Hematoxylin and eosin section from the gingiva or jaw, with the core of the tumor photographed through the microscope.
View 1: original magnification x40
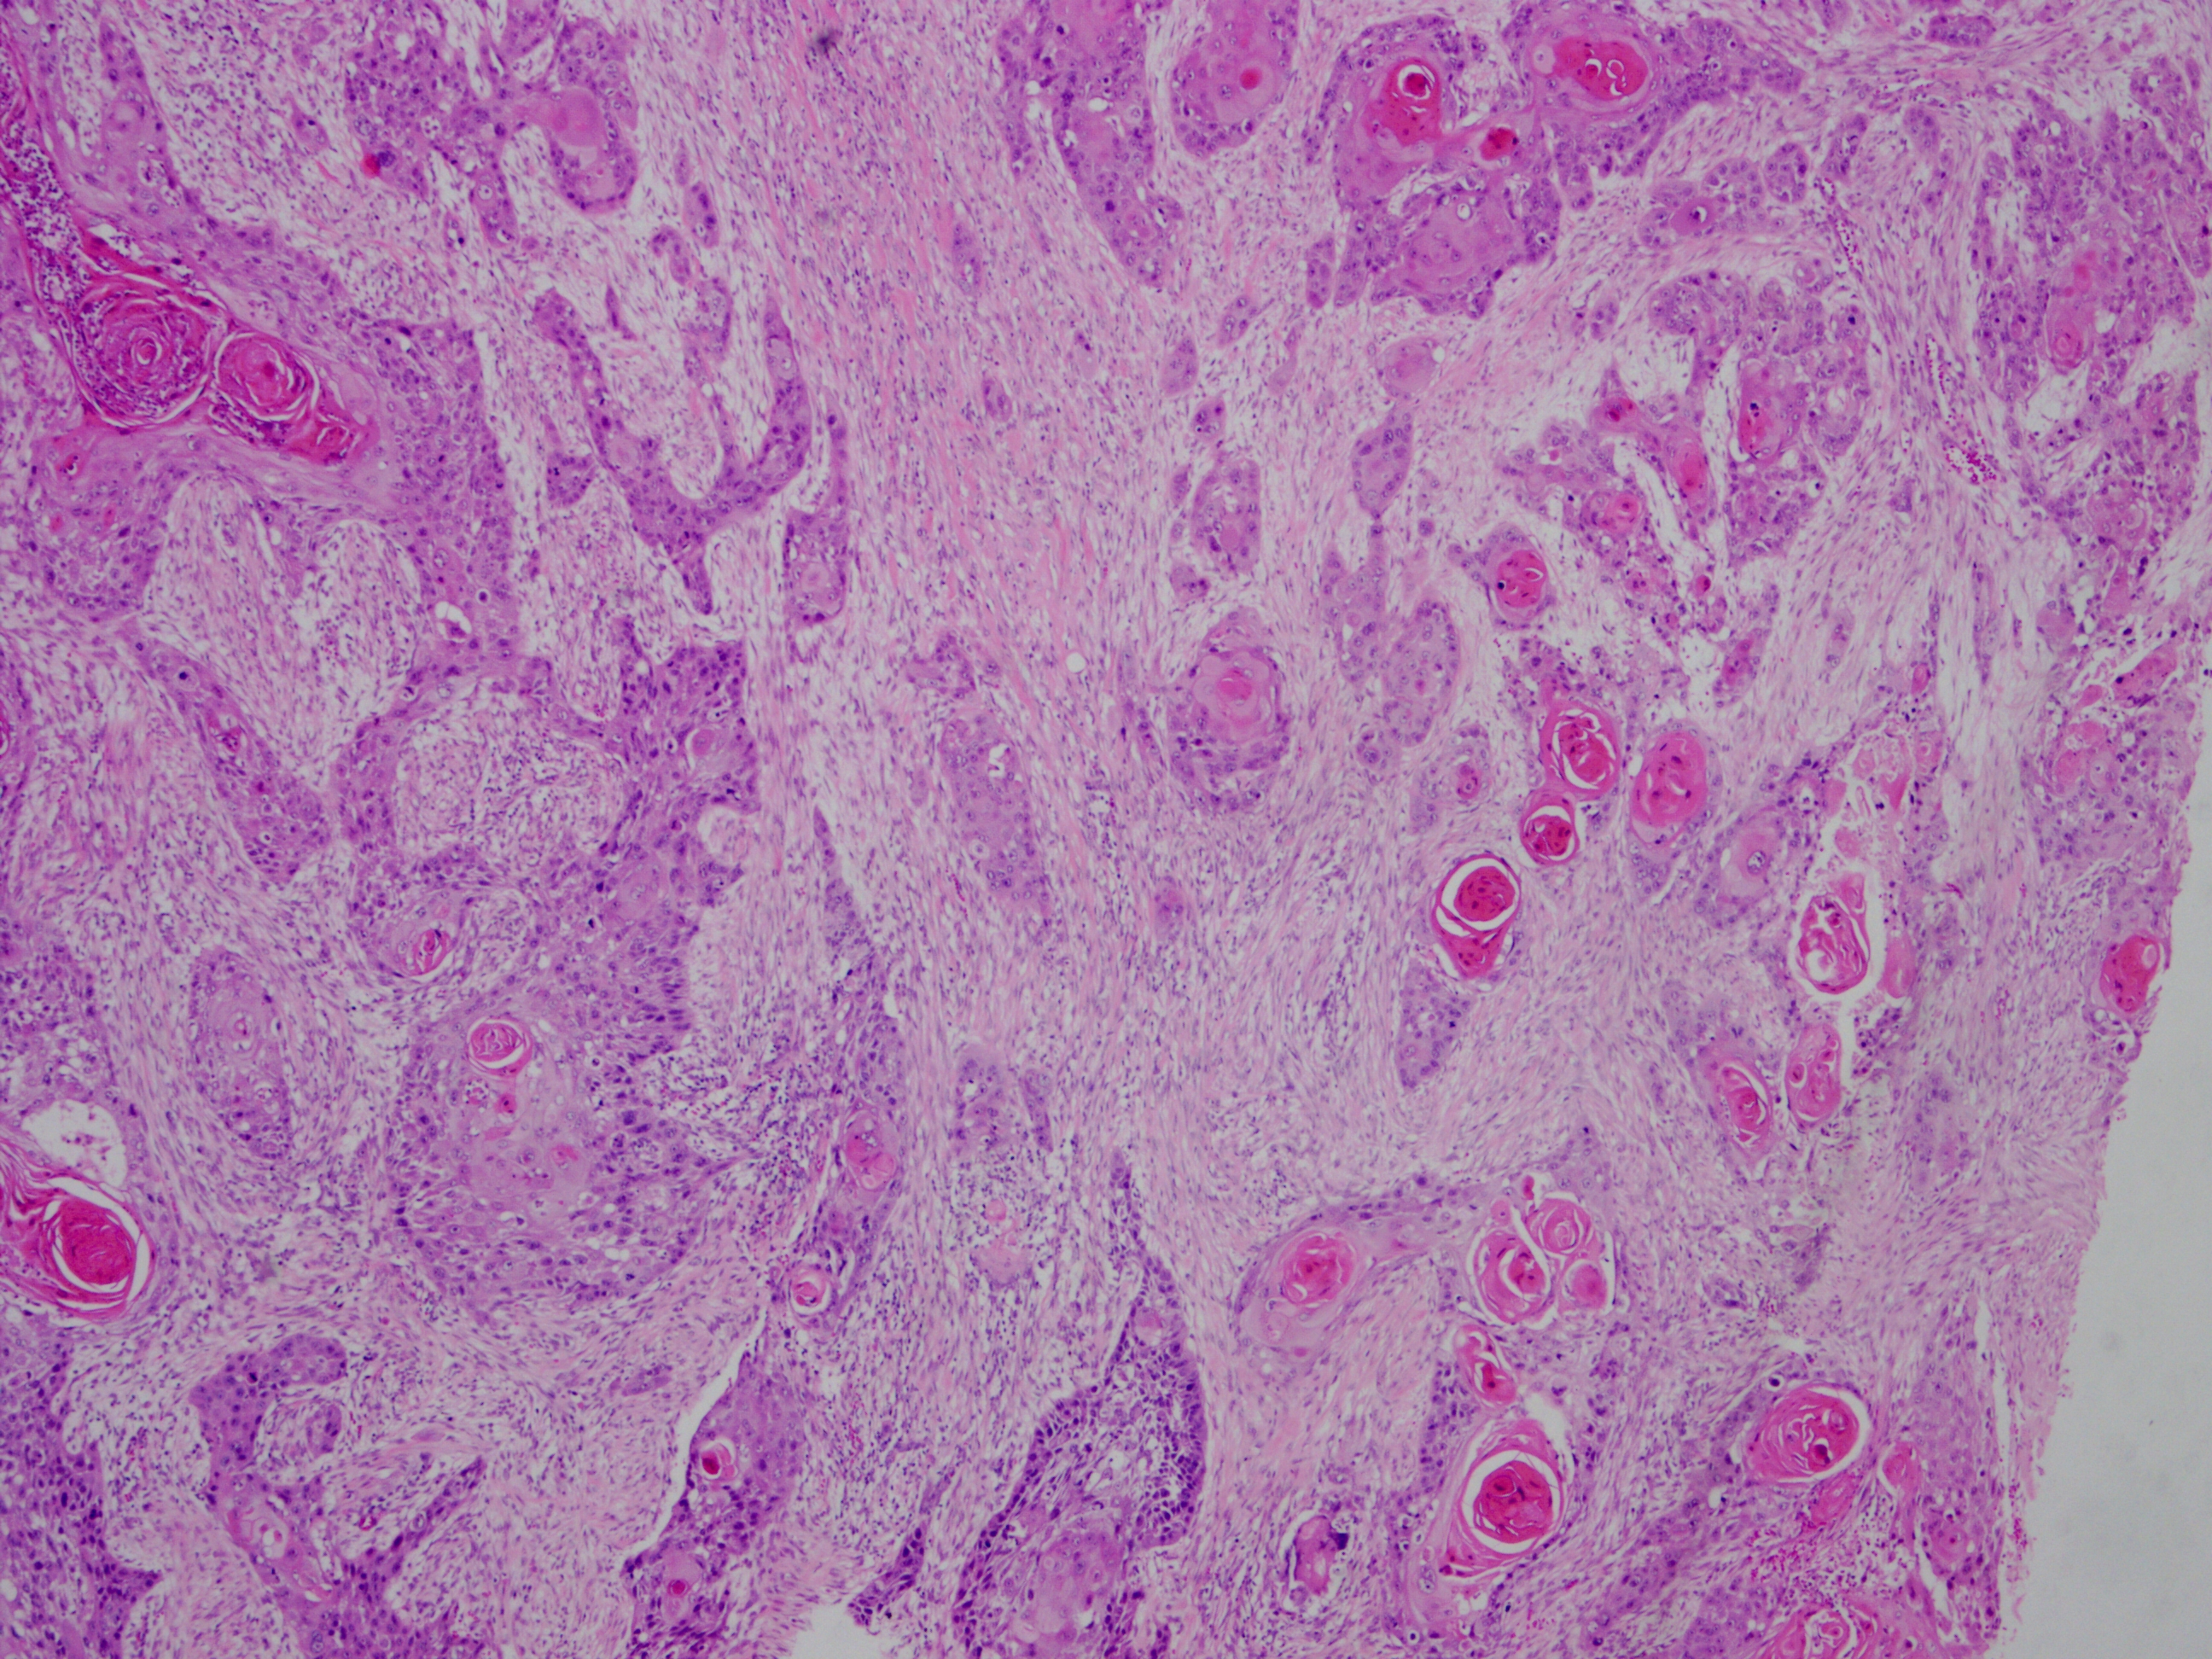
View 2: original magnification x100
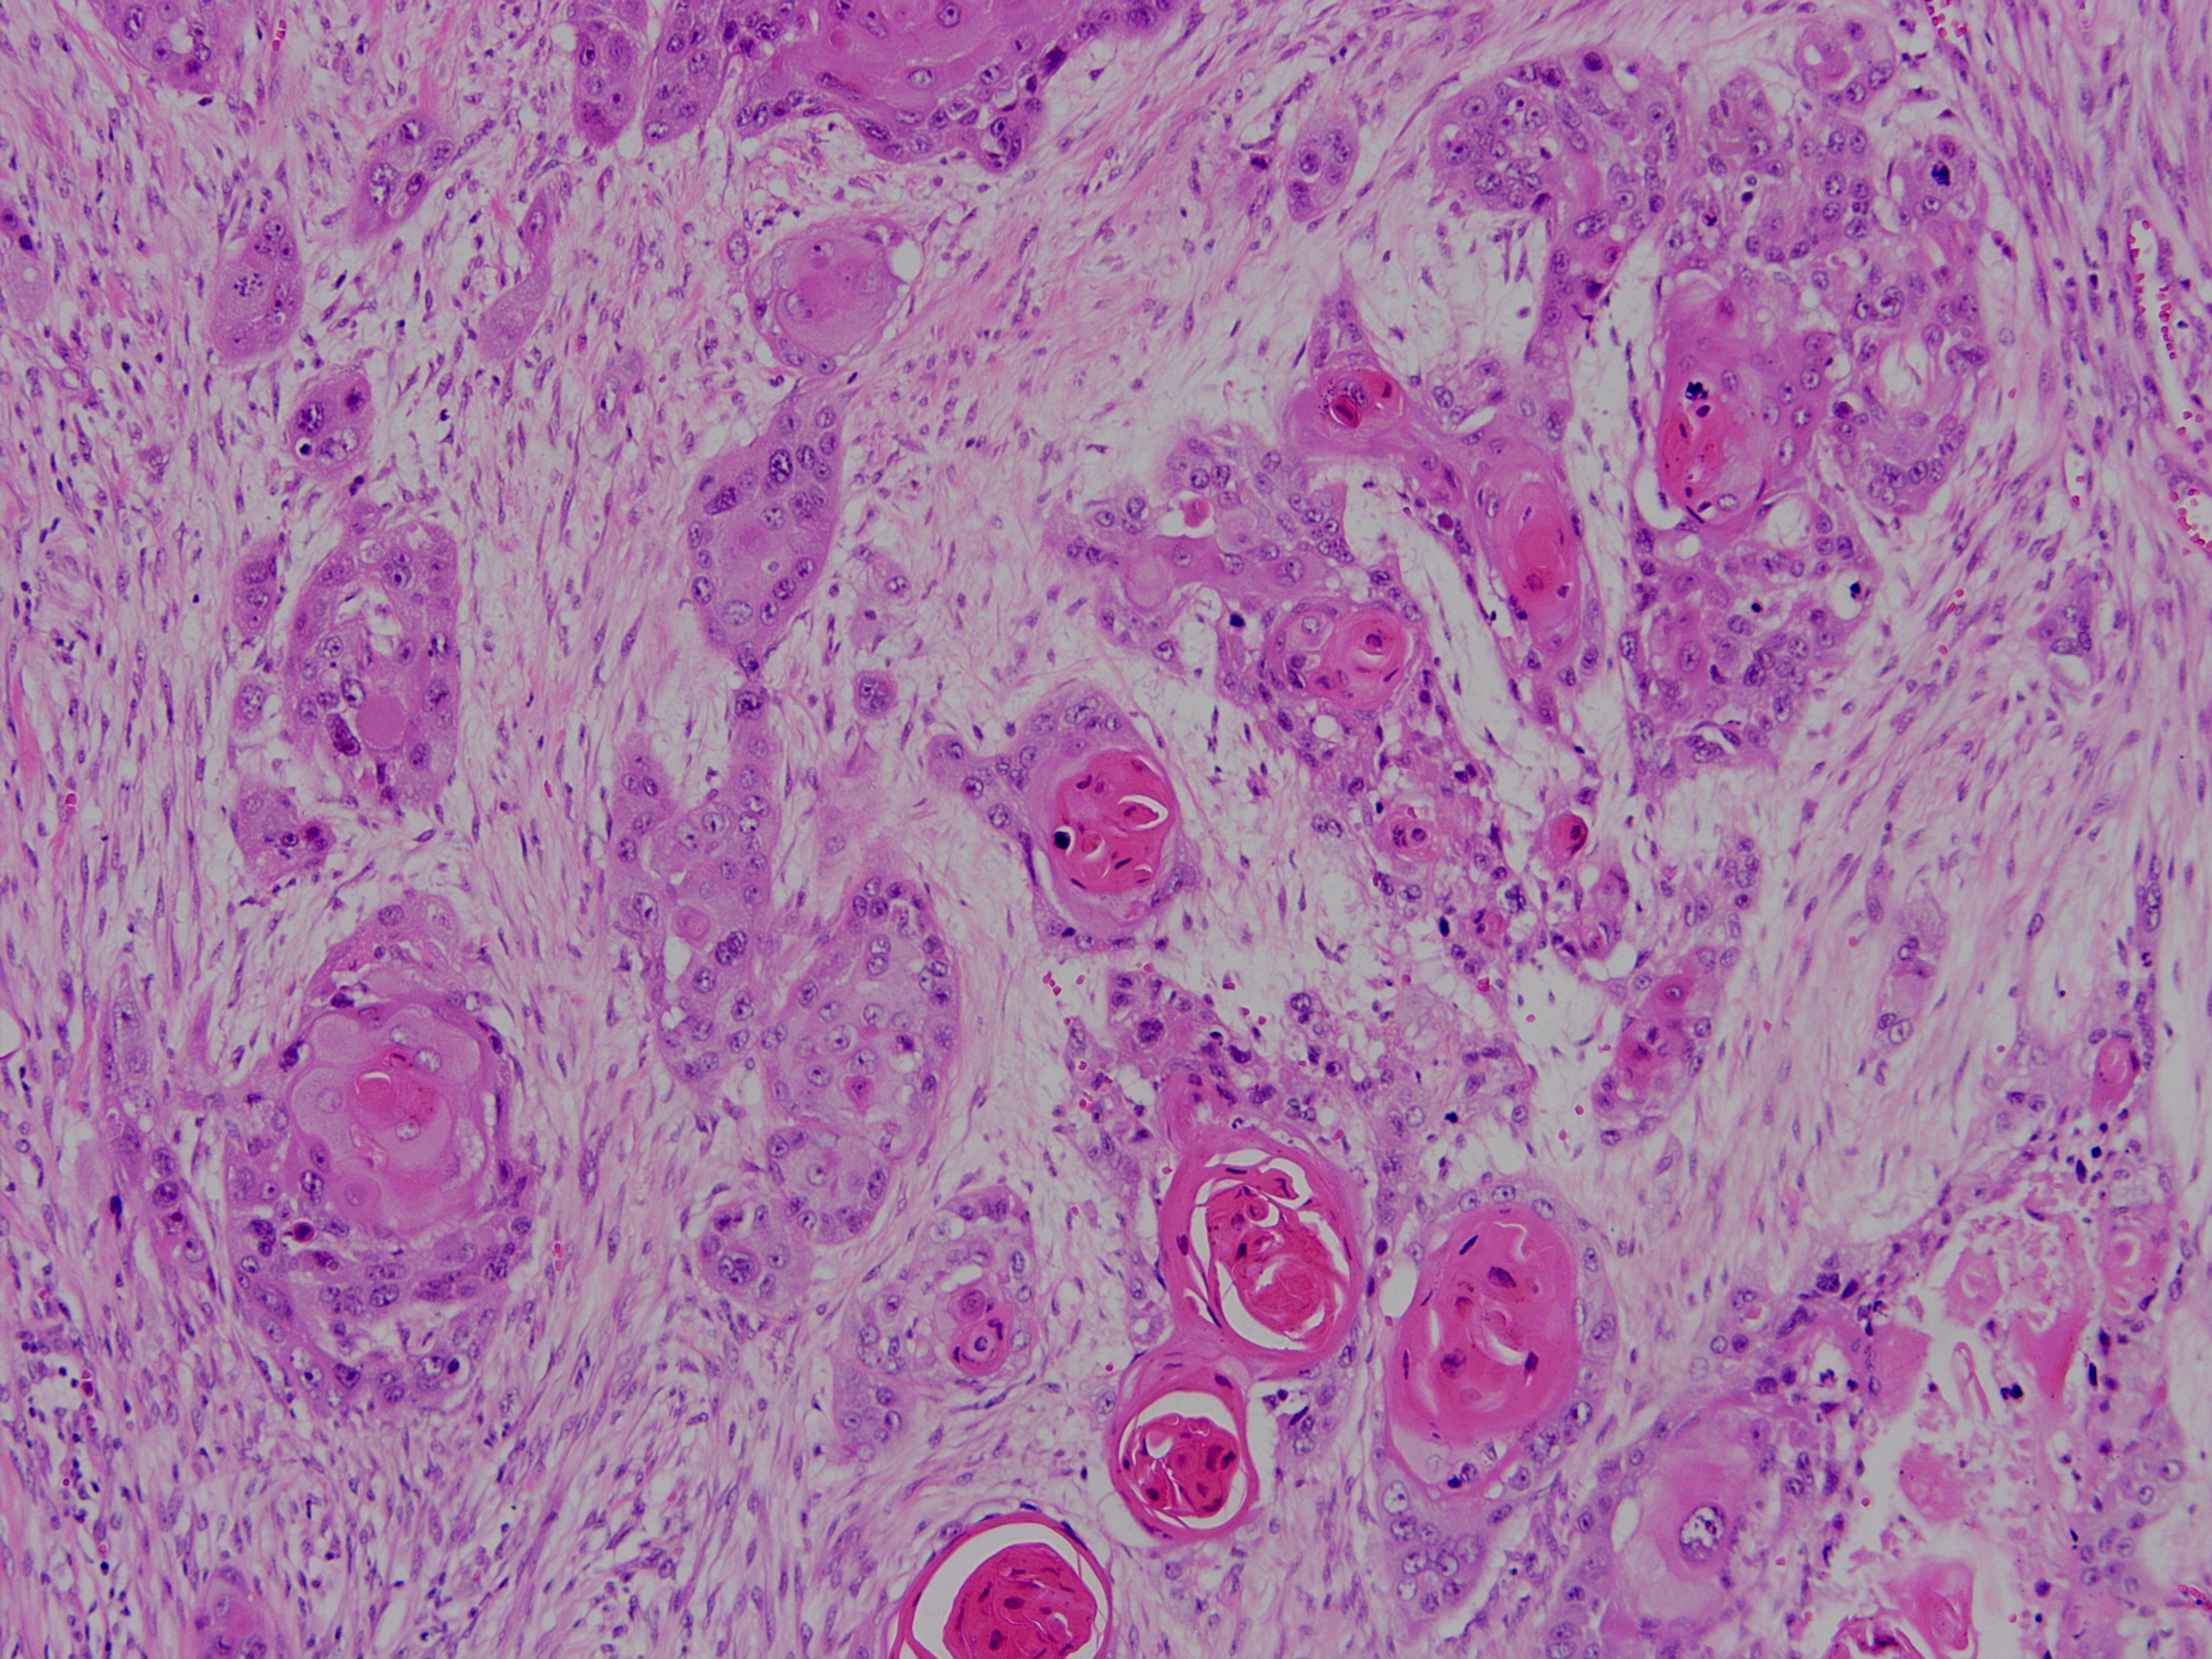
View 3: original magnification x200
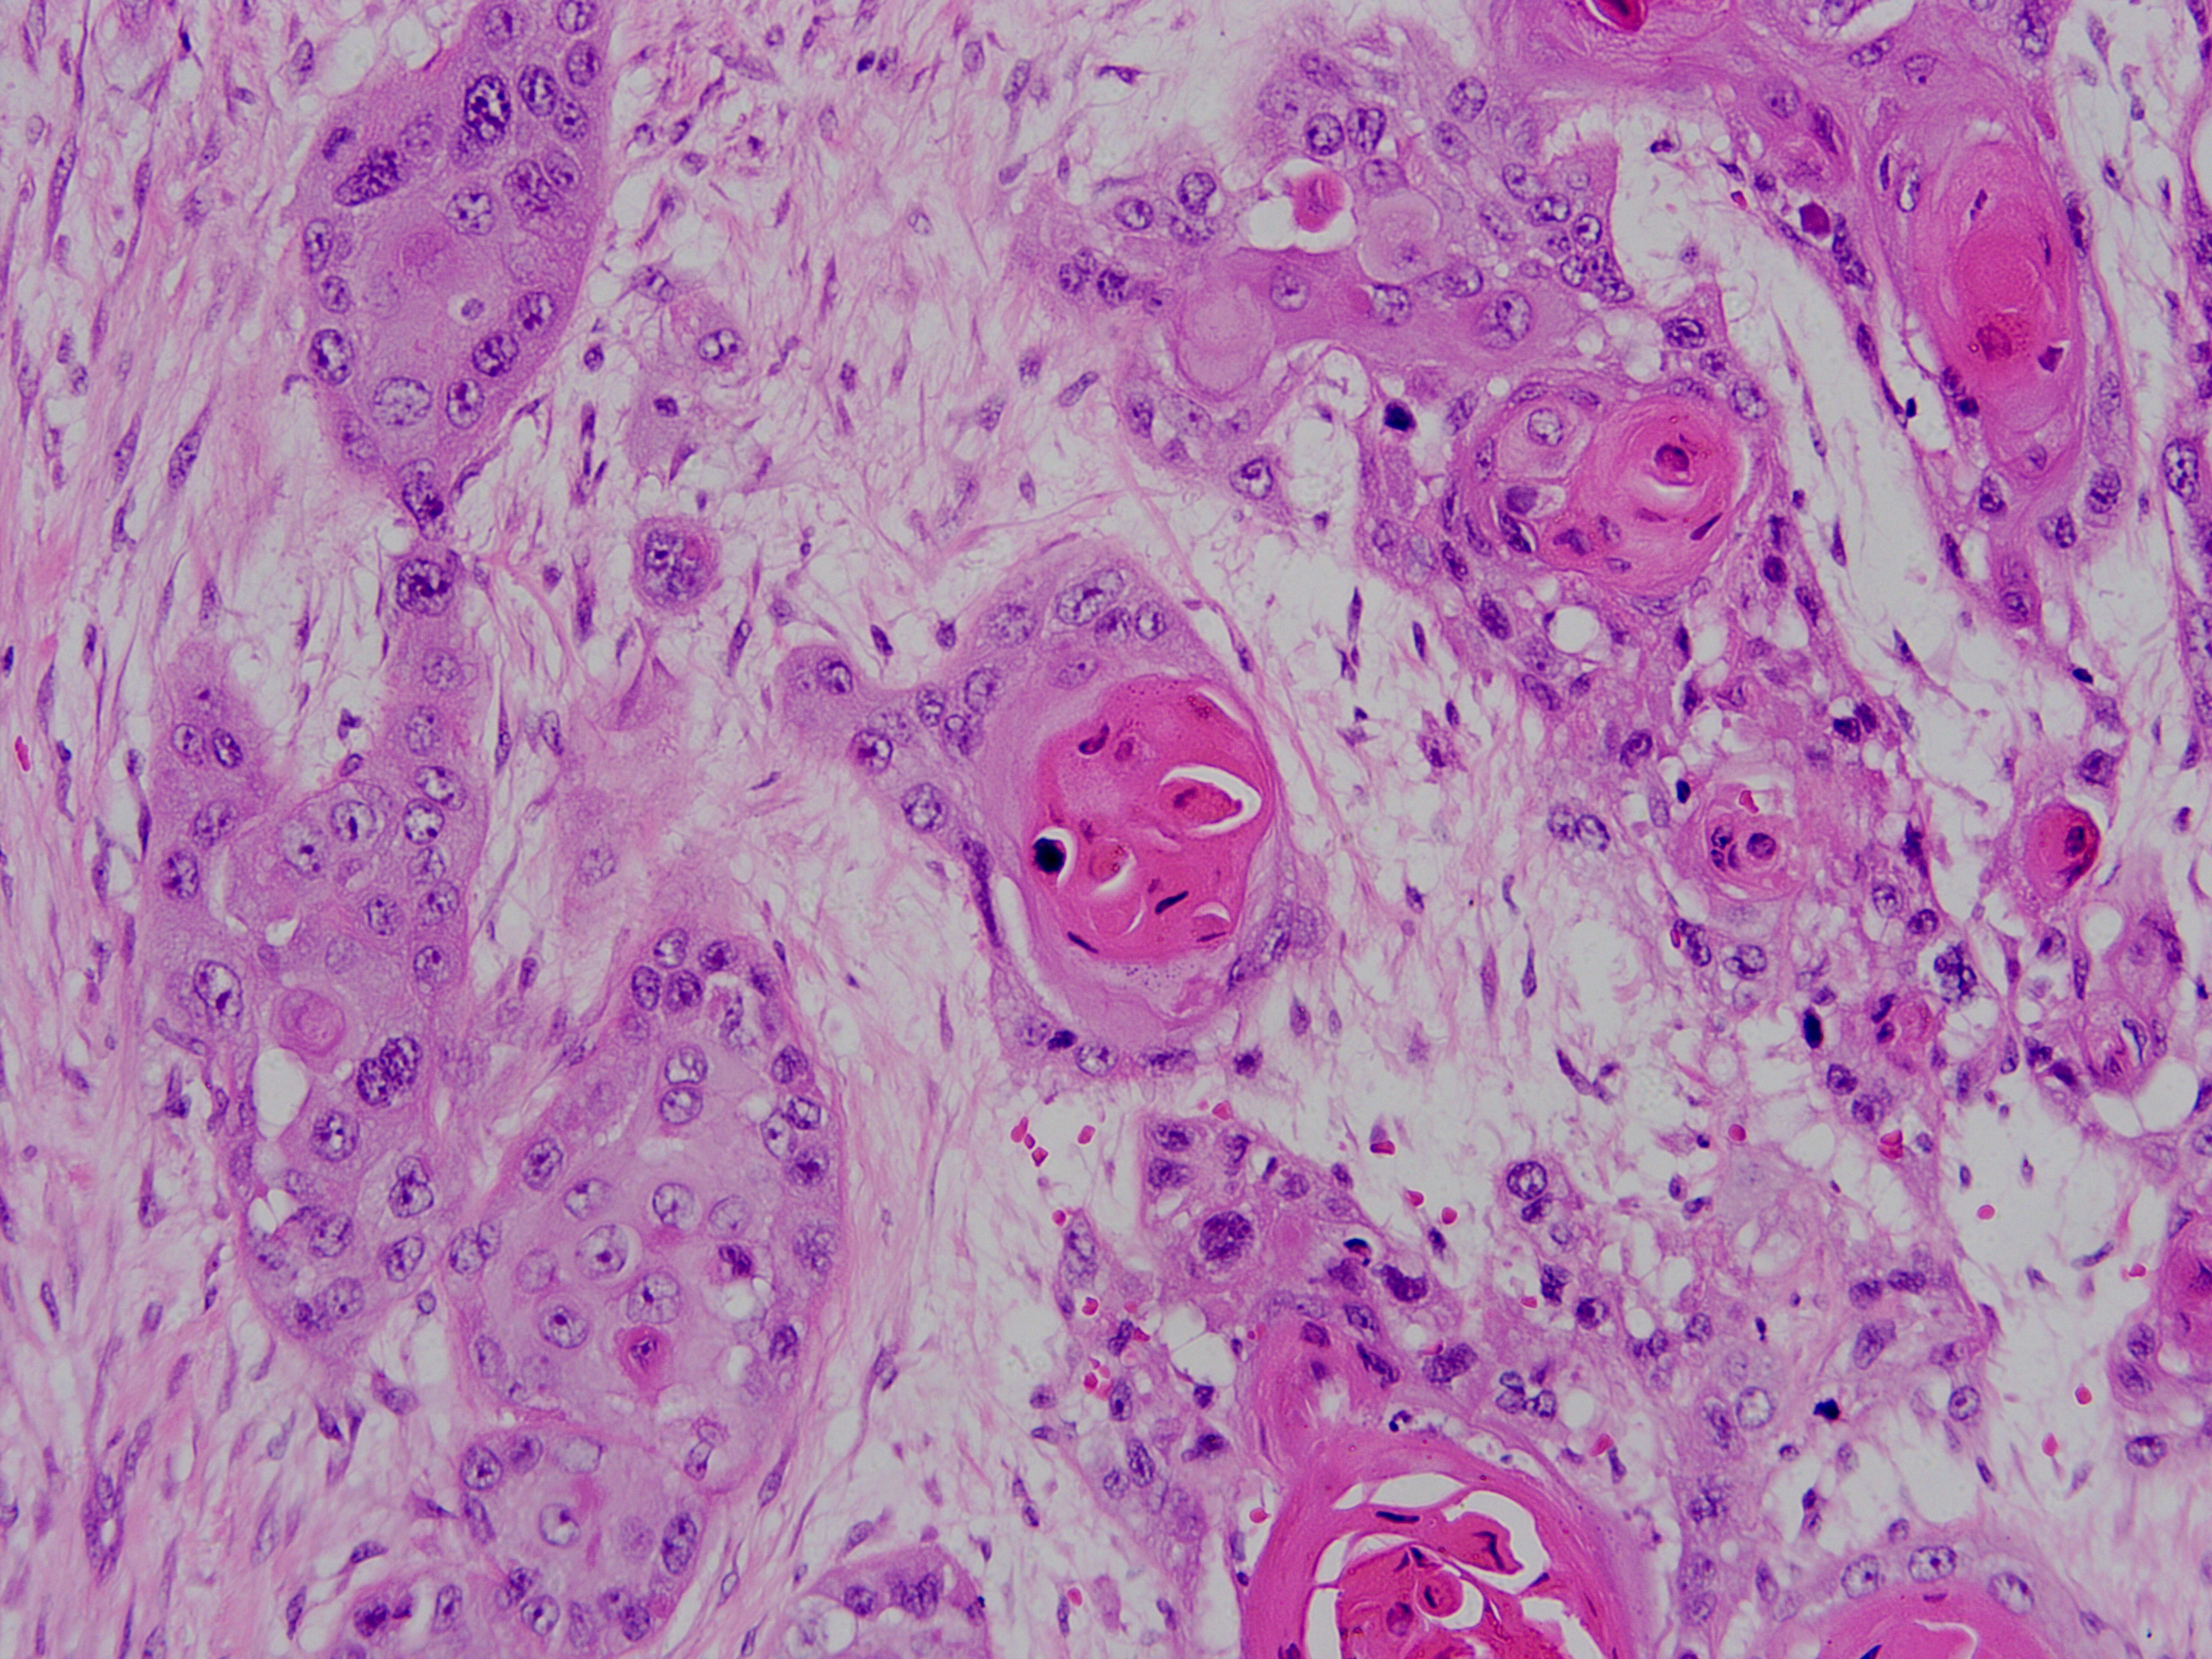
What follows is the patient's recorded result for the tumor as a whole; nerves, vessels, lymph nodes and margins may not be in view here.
The diagnosis is squamous cell carcinoma (SCC), moderately differentiated. The record does not list perineural invasion, vascular invasion or lymph node metastasis. The record gives the resection margin as negative.